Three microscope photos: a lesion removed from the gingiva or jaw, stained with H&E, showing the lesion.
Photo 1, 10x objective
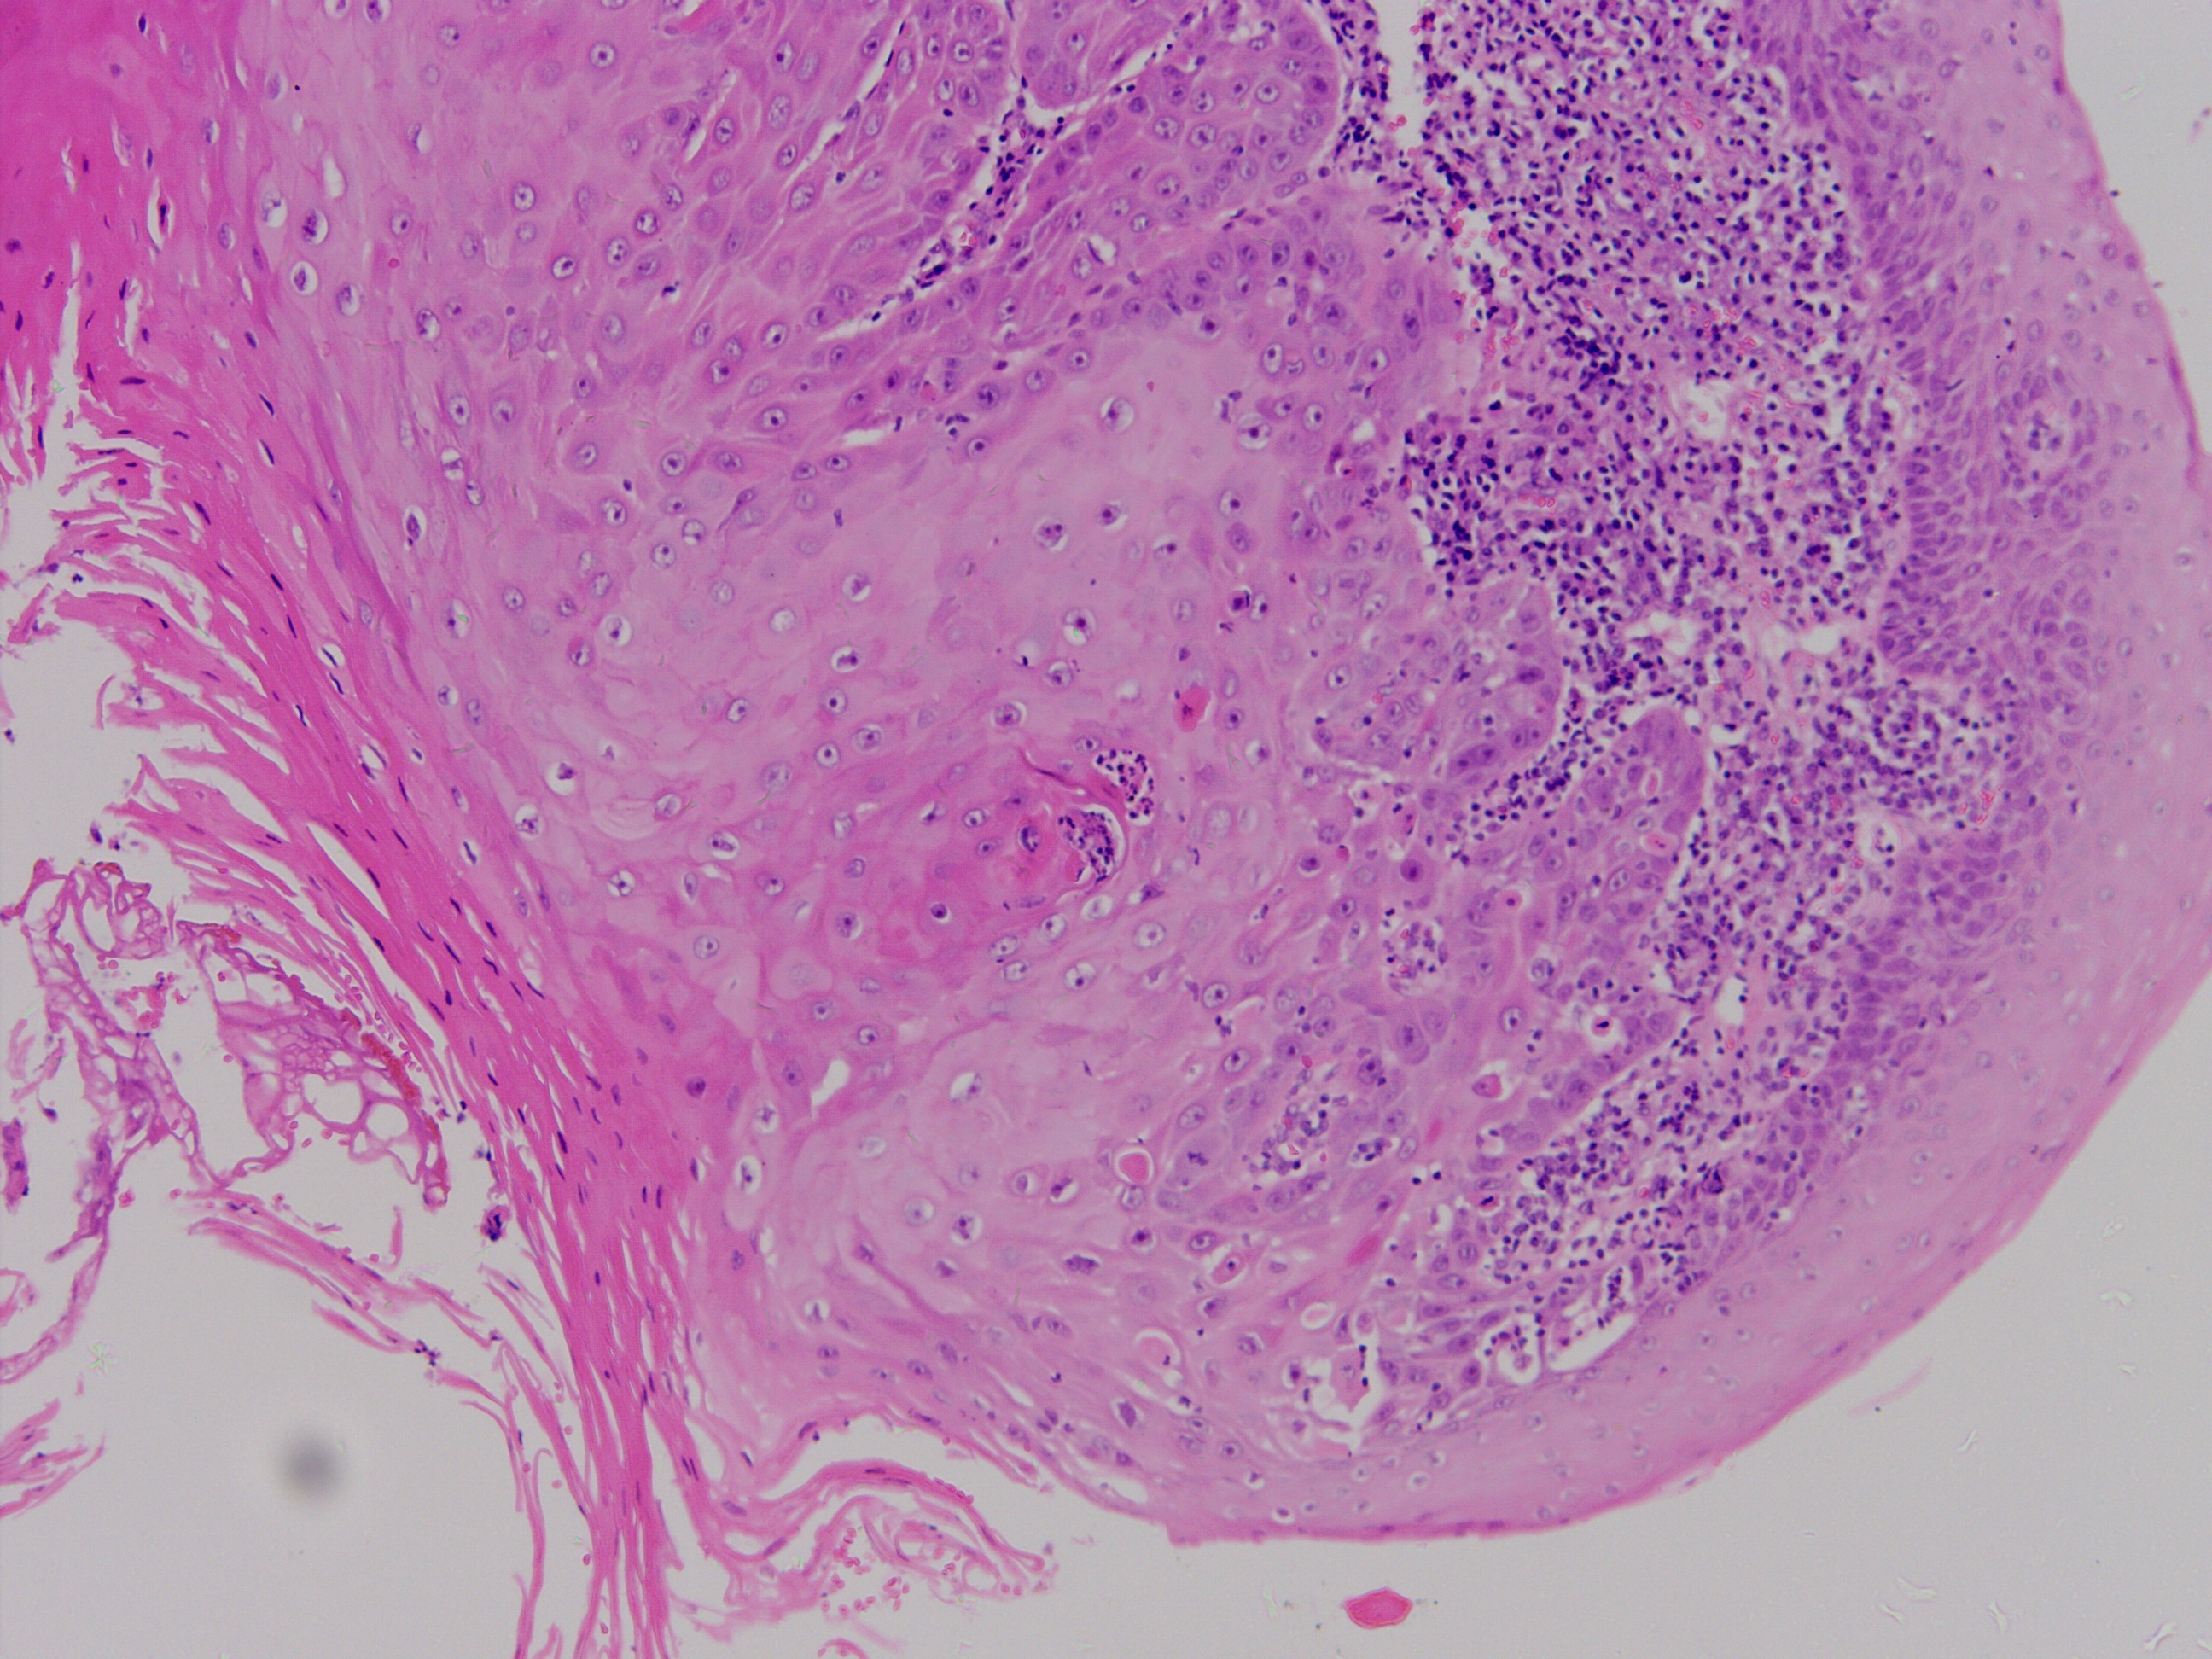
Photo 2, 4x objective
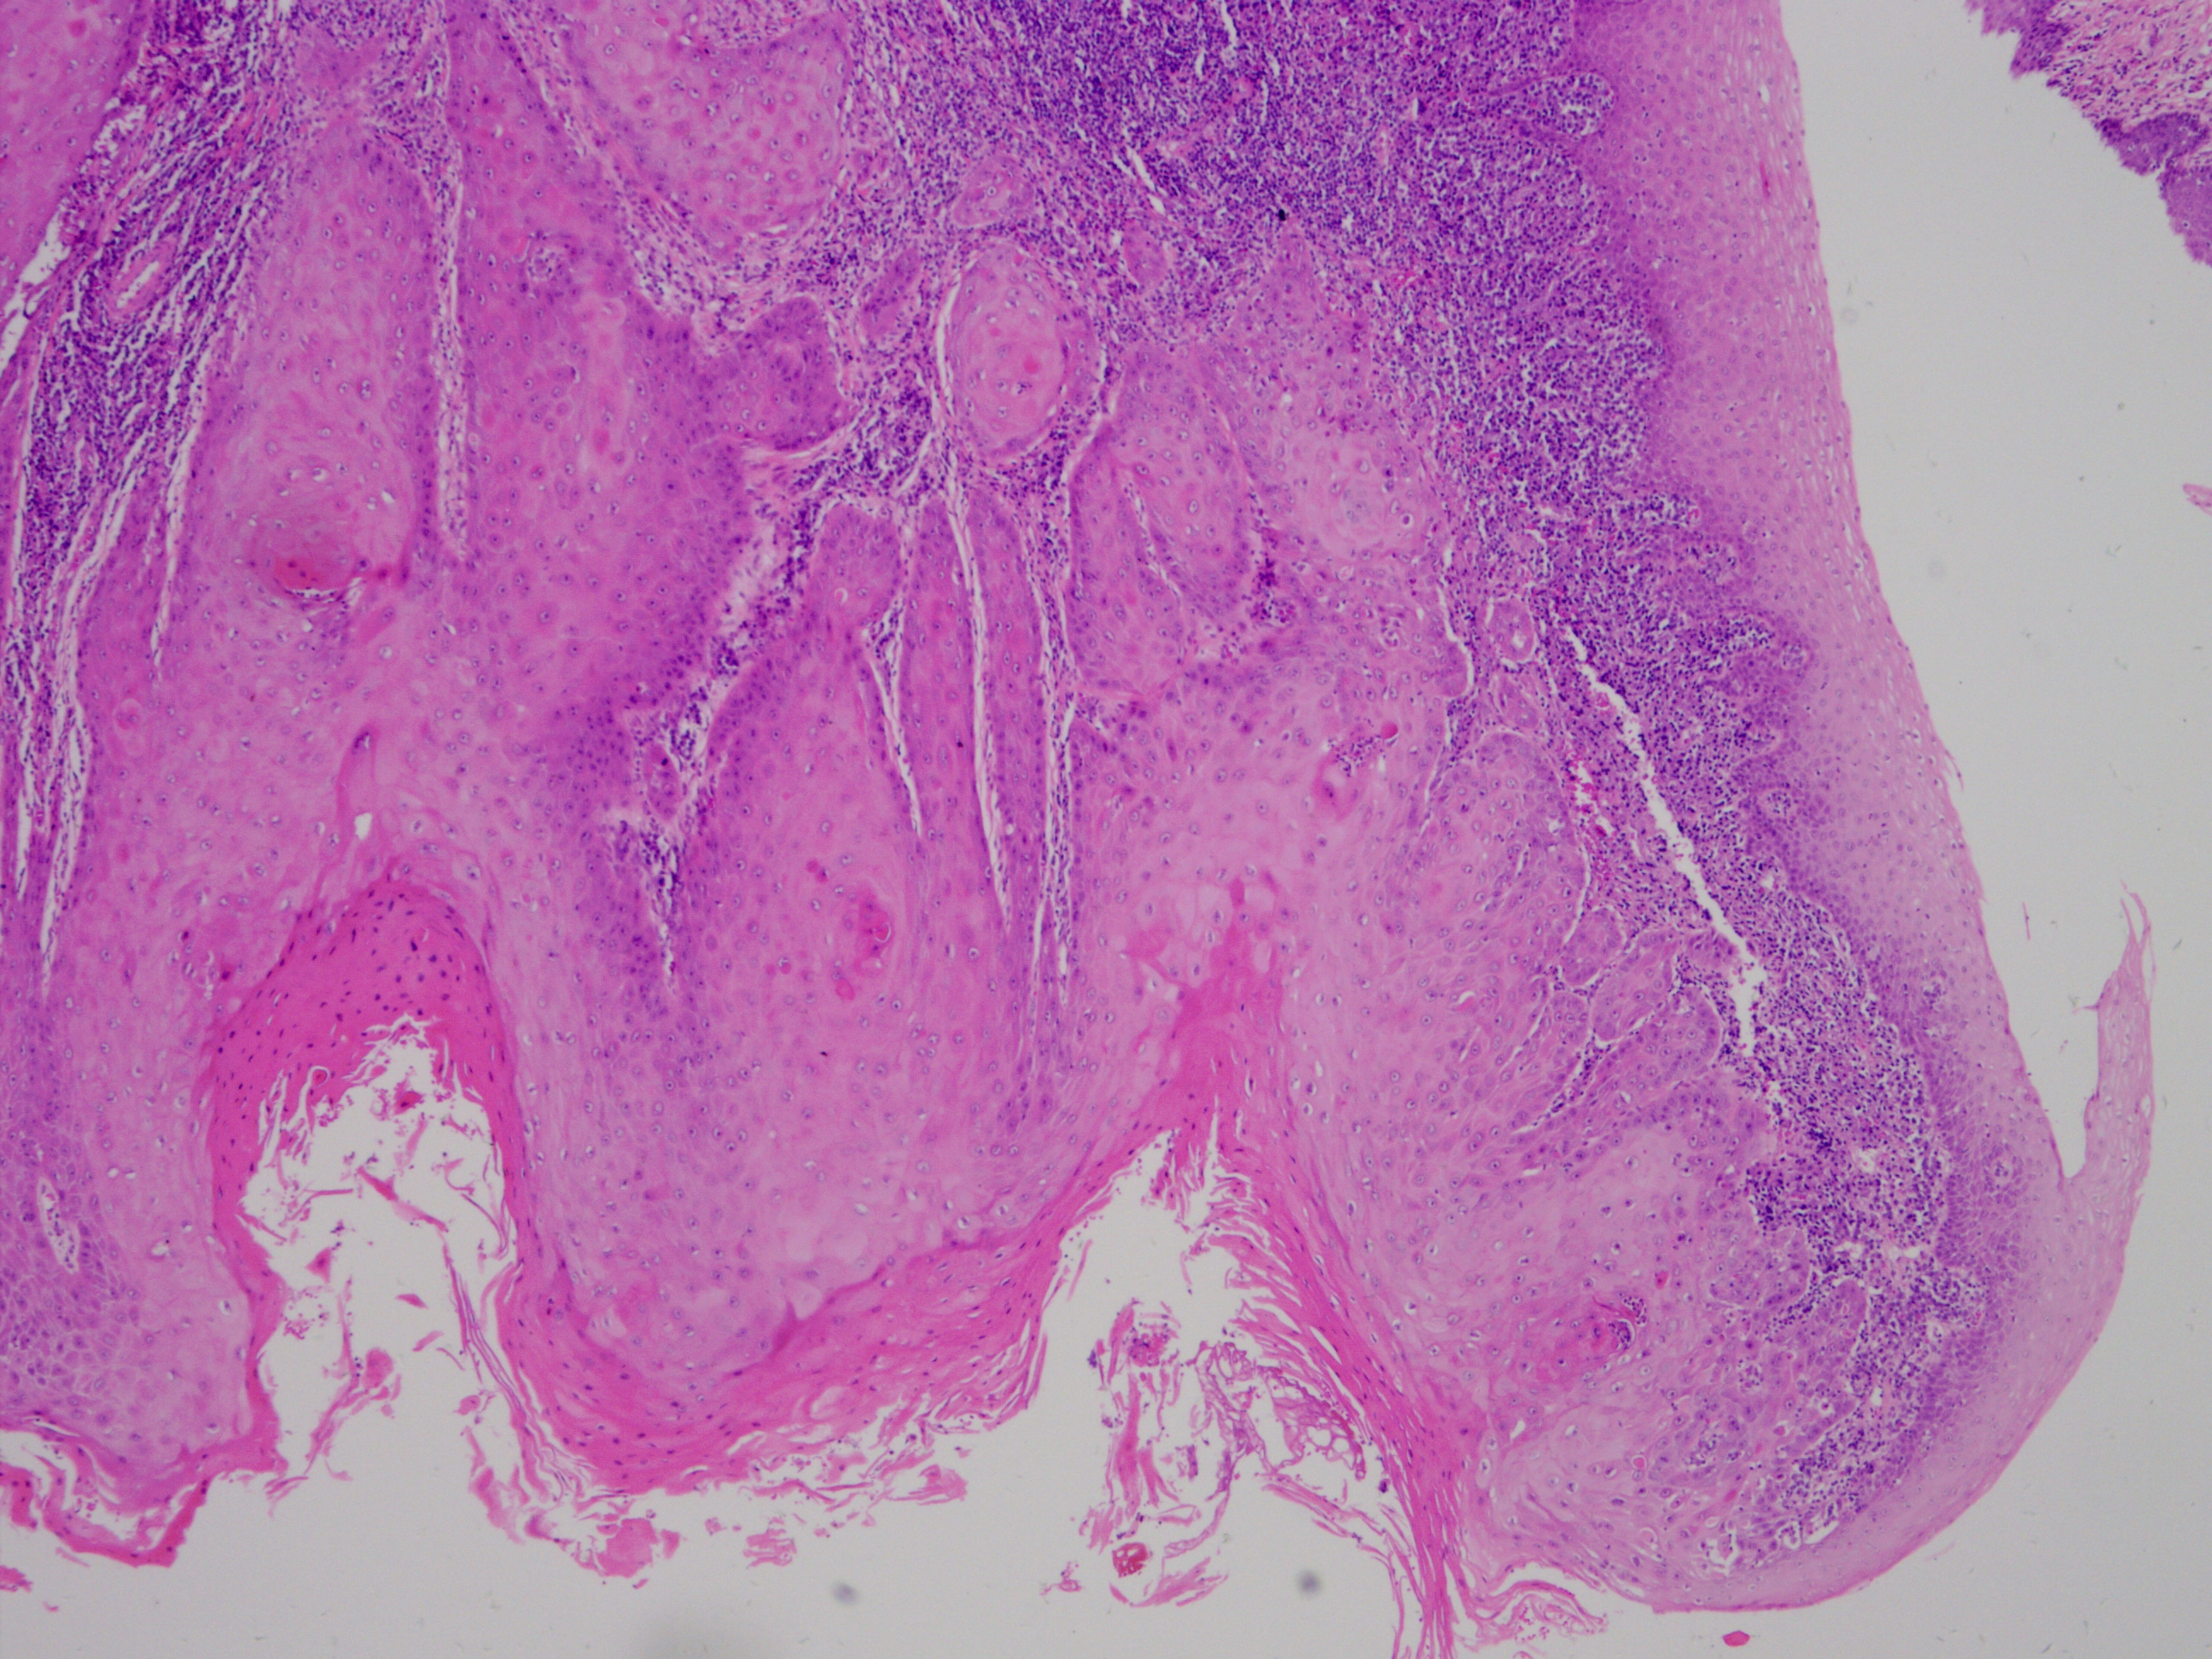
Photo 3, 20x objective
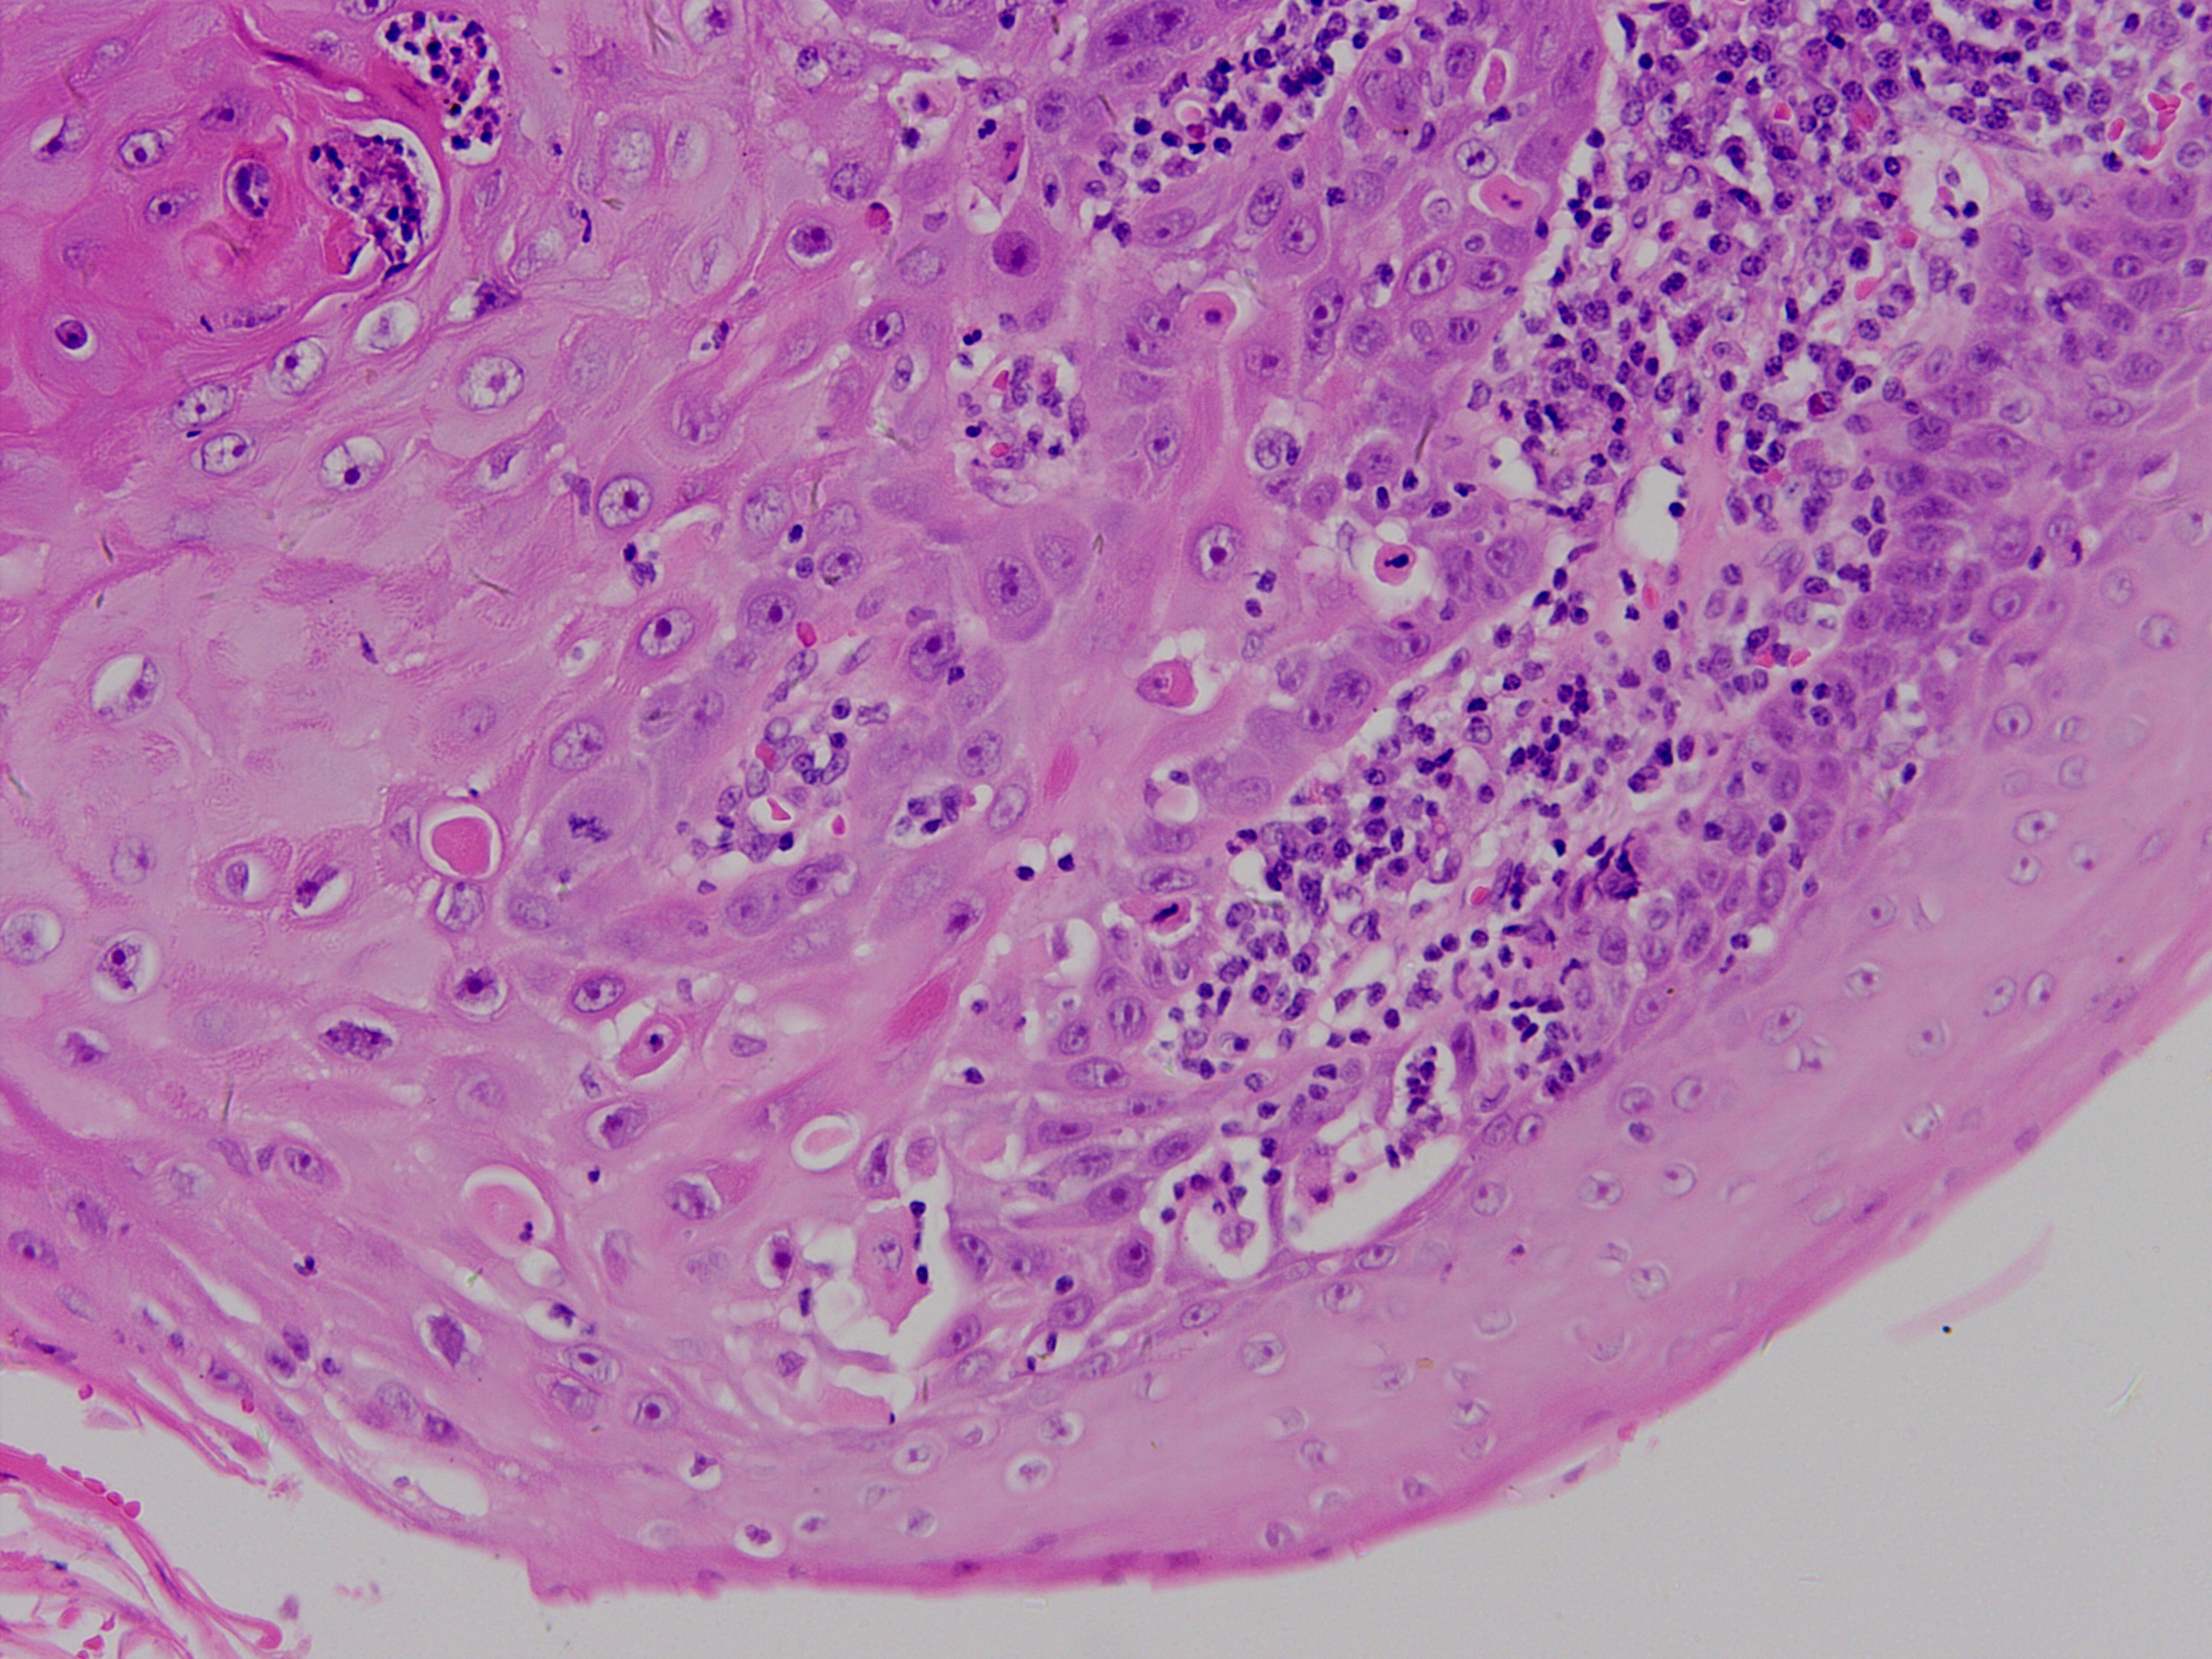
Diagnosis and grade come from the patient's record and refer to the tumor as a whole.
The tumor was diagnosed as oral squamous cell carcinoma, well differentiated.